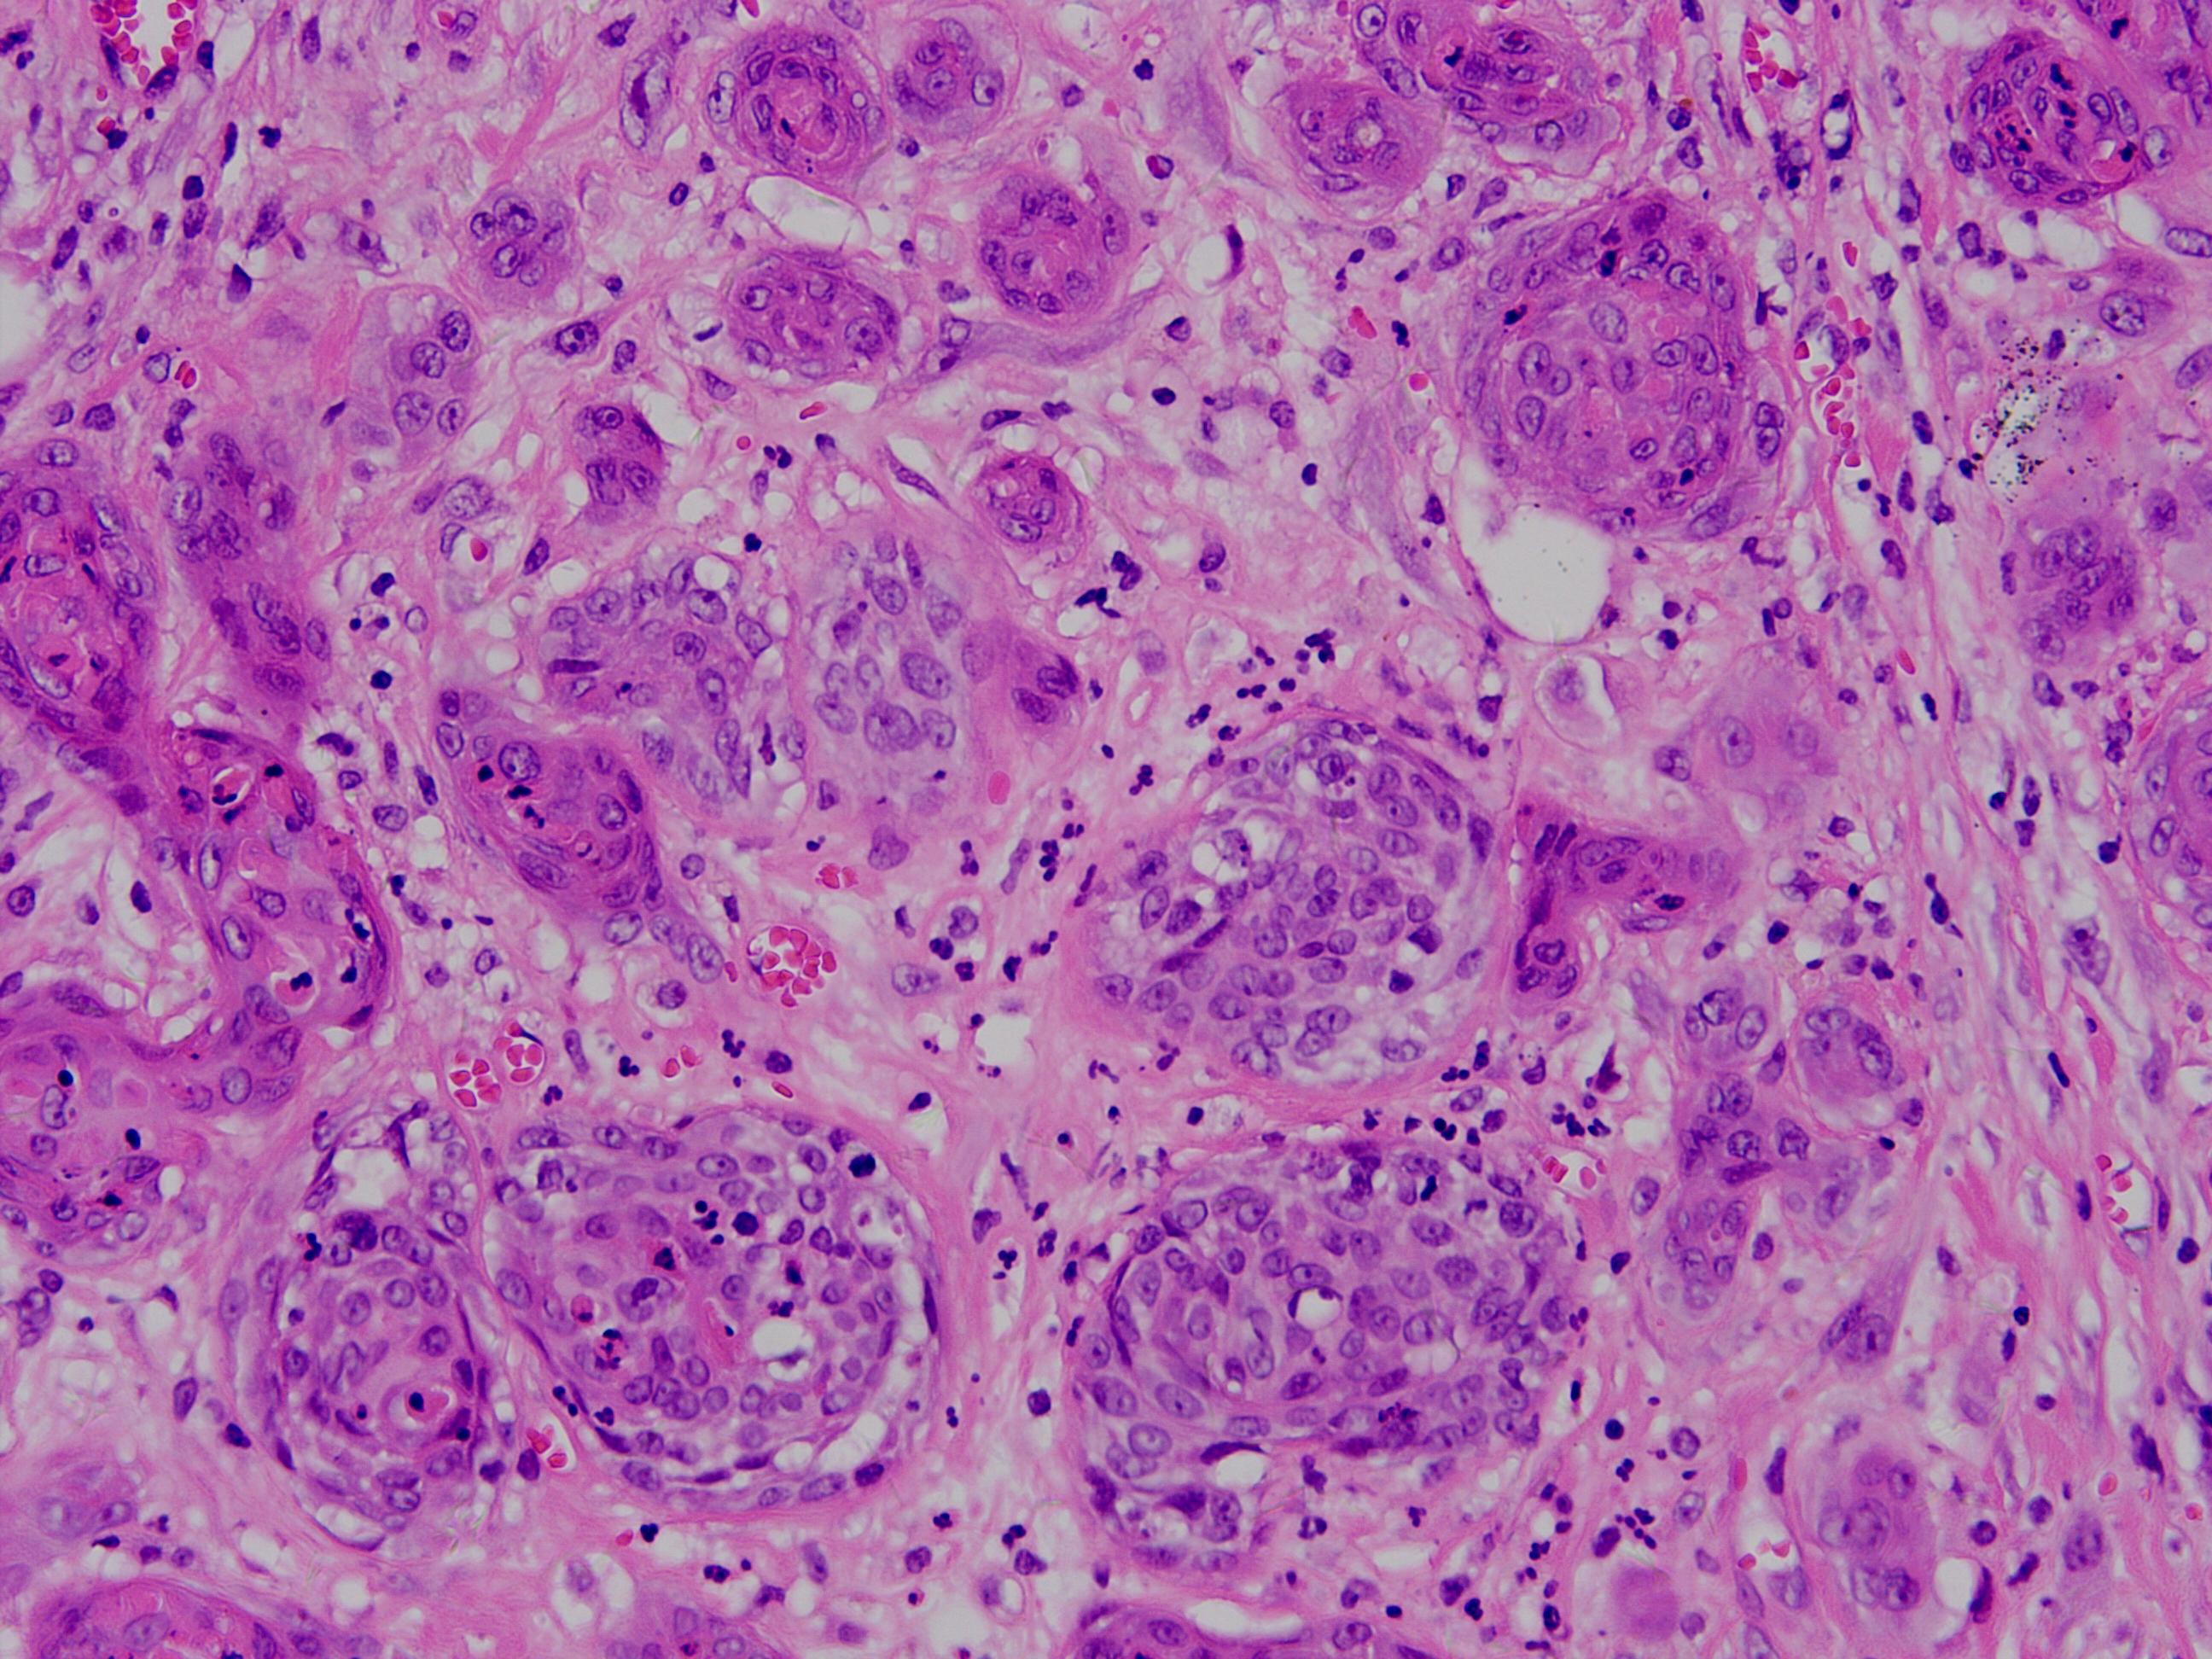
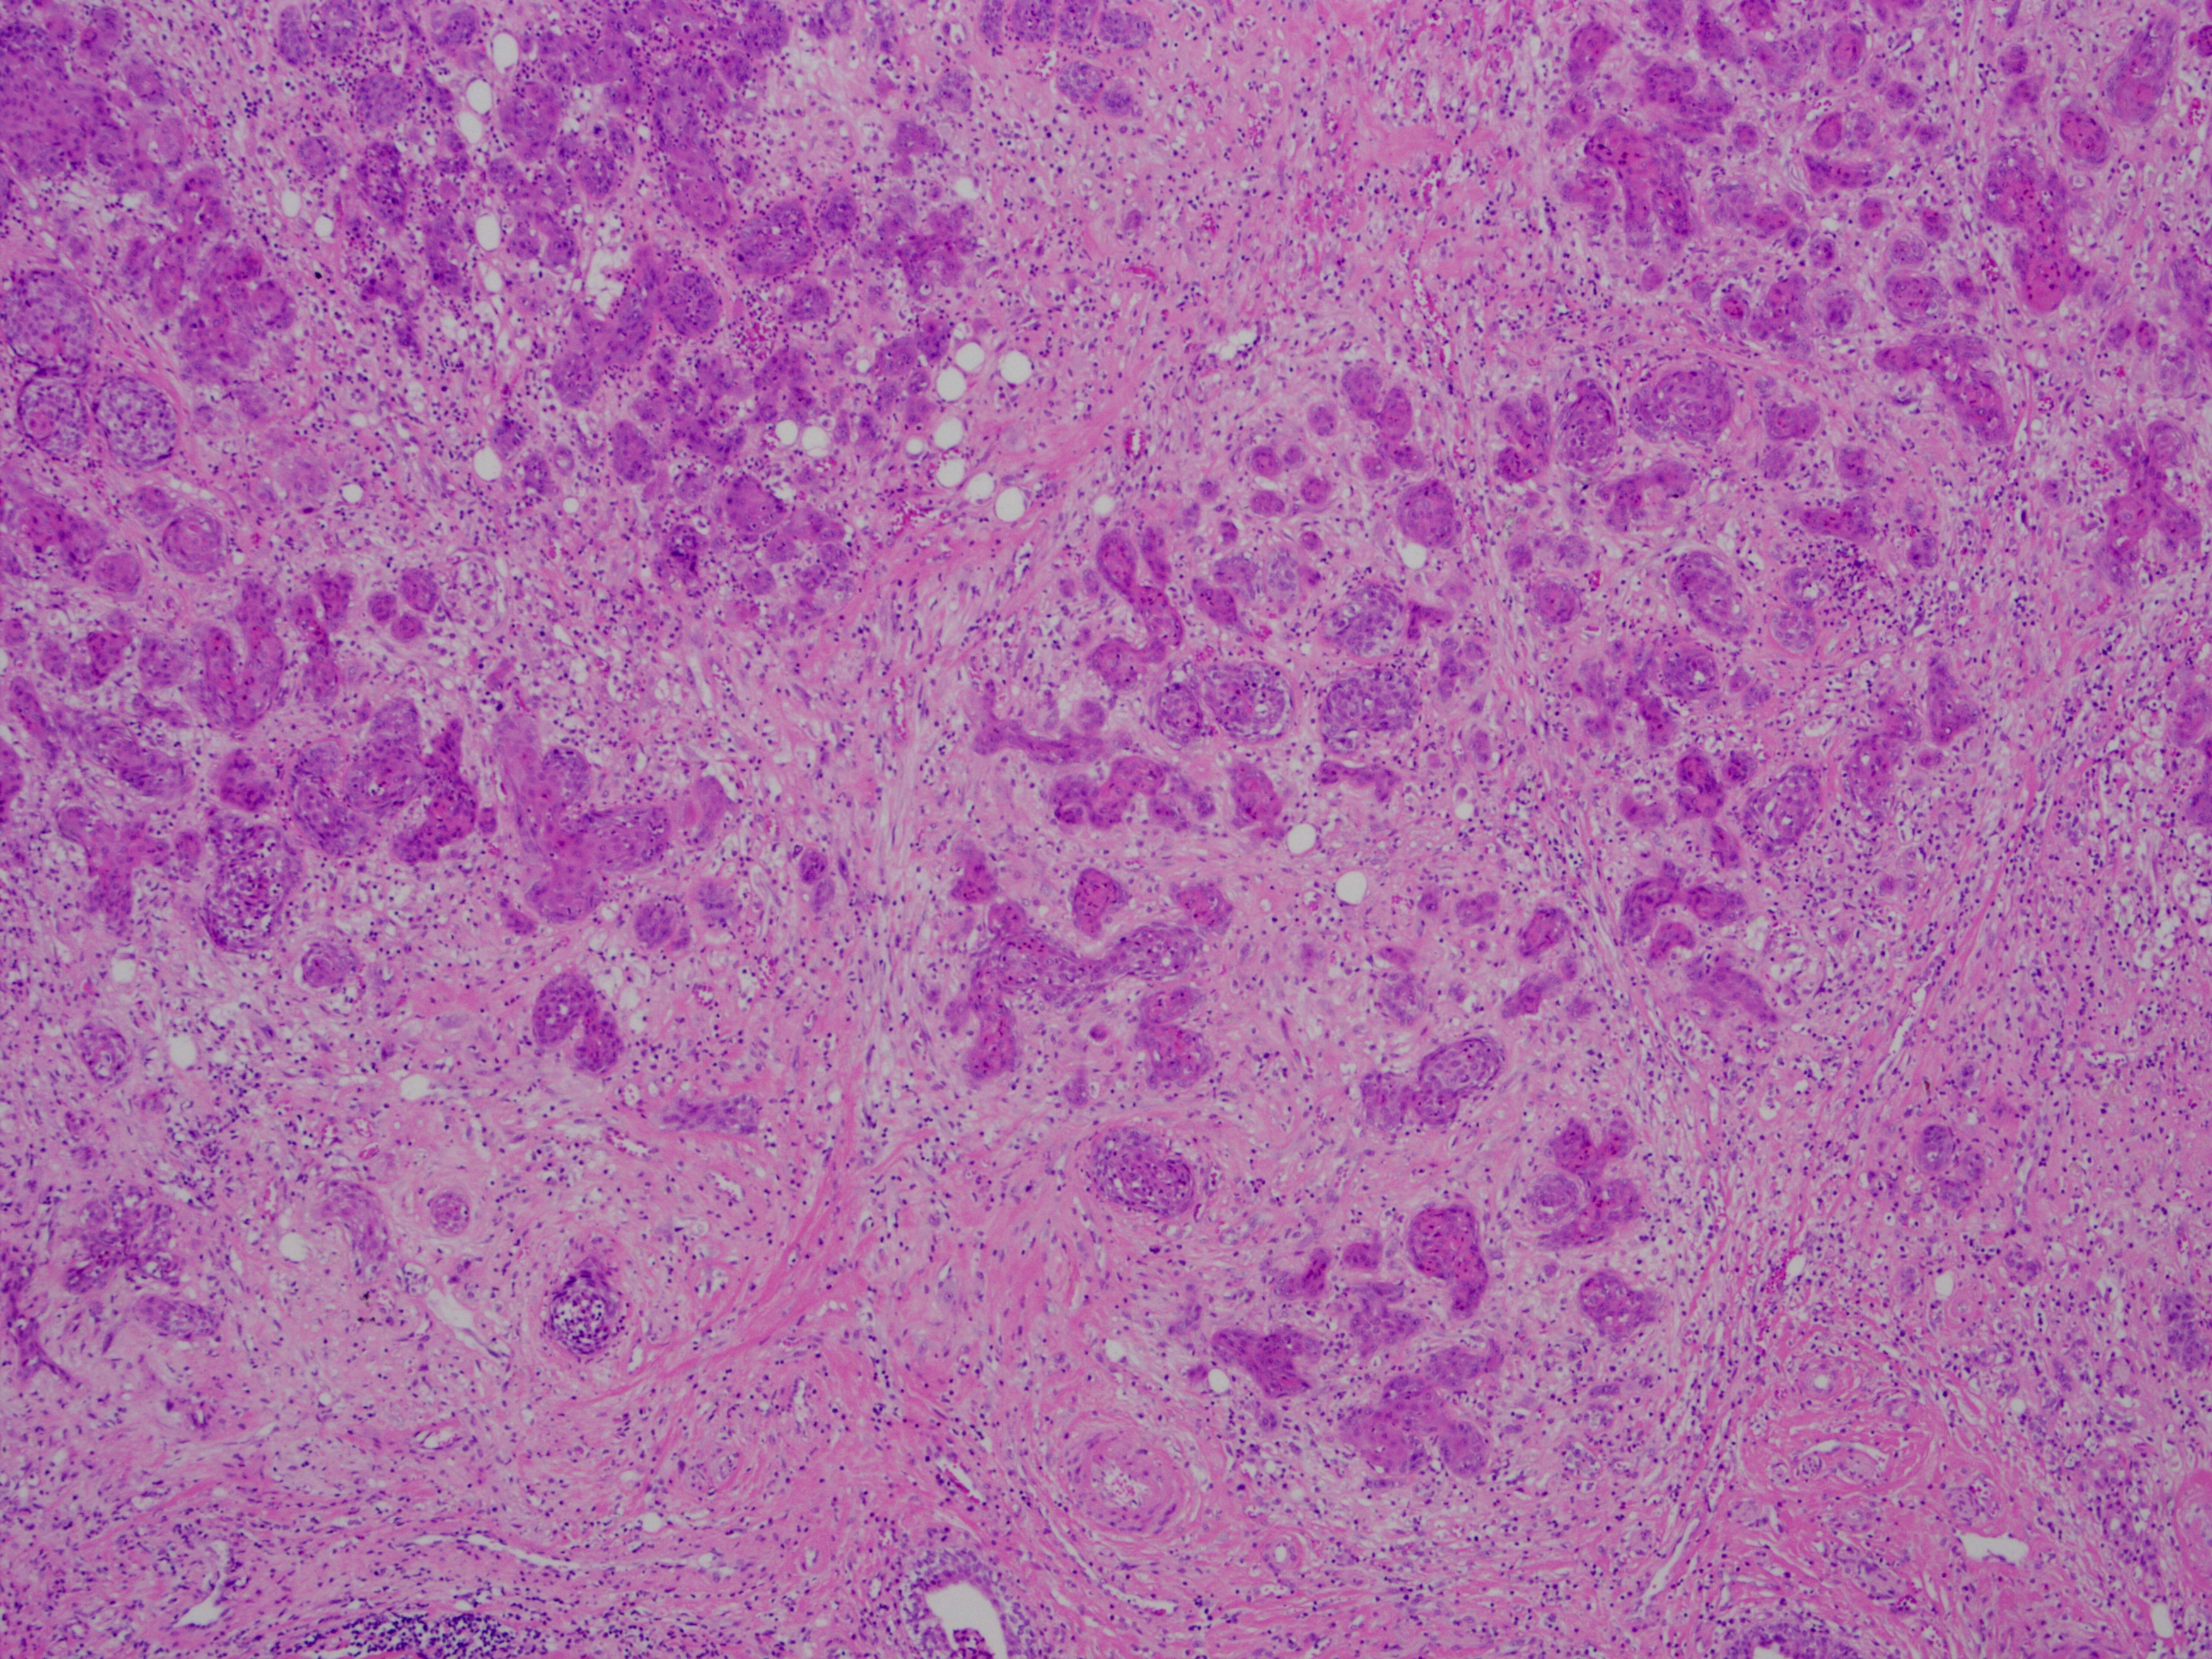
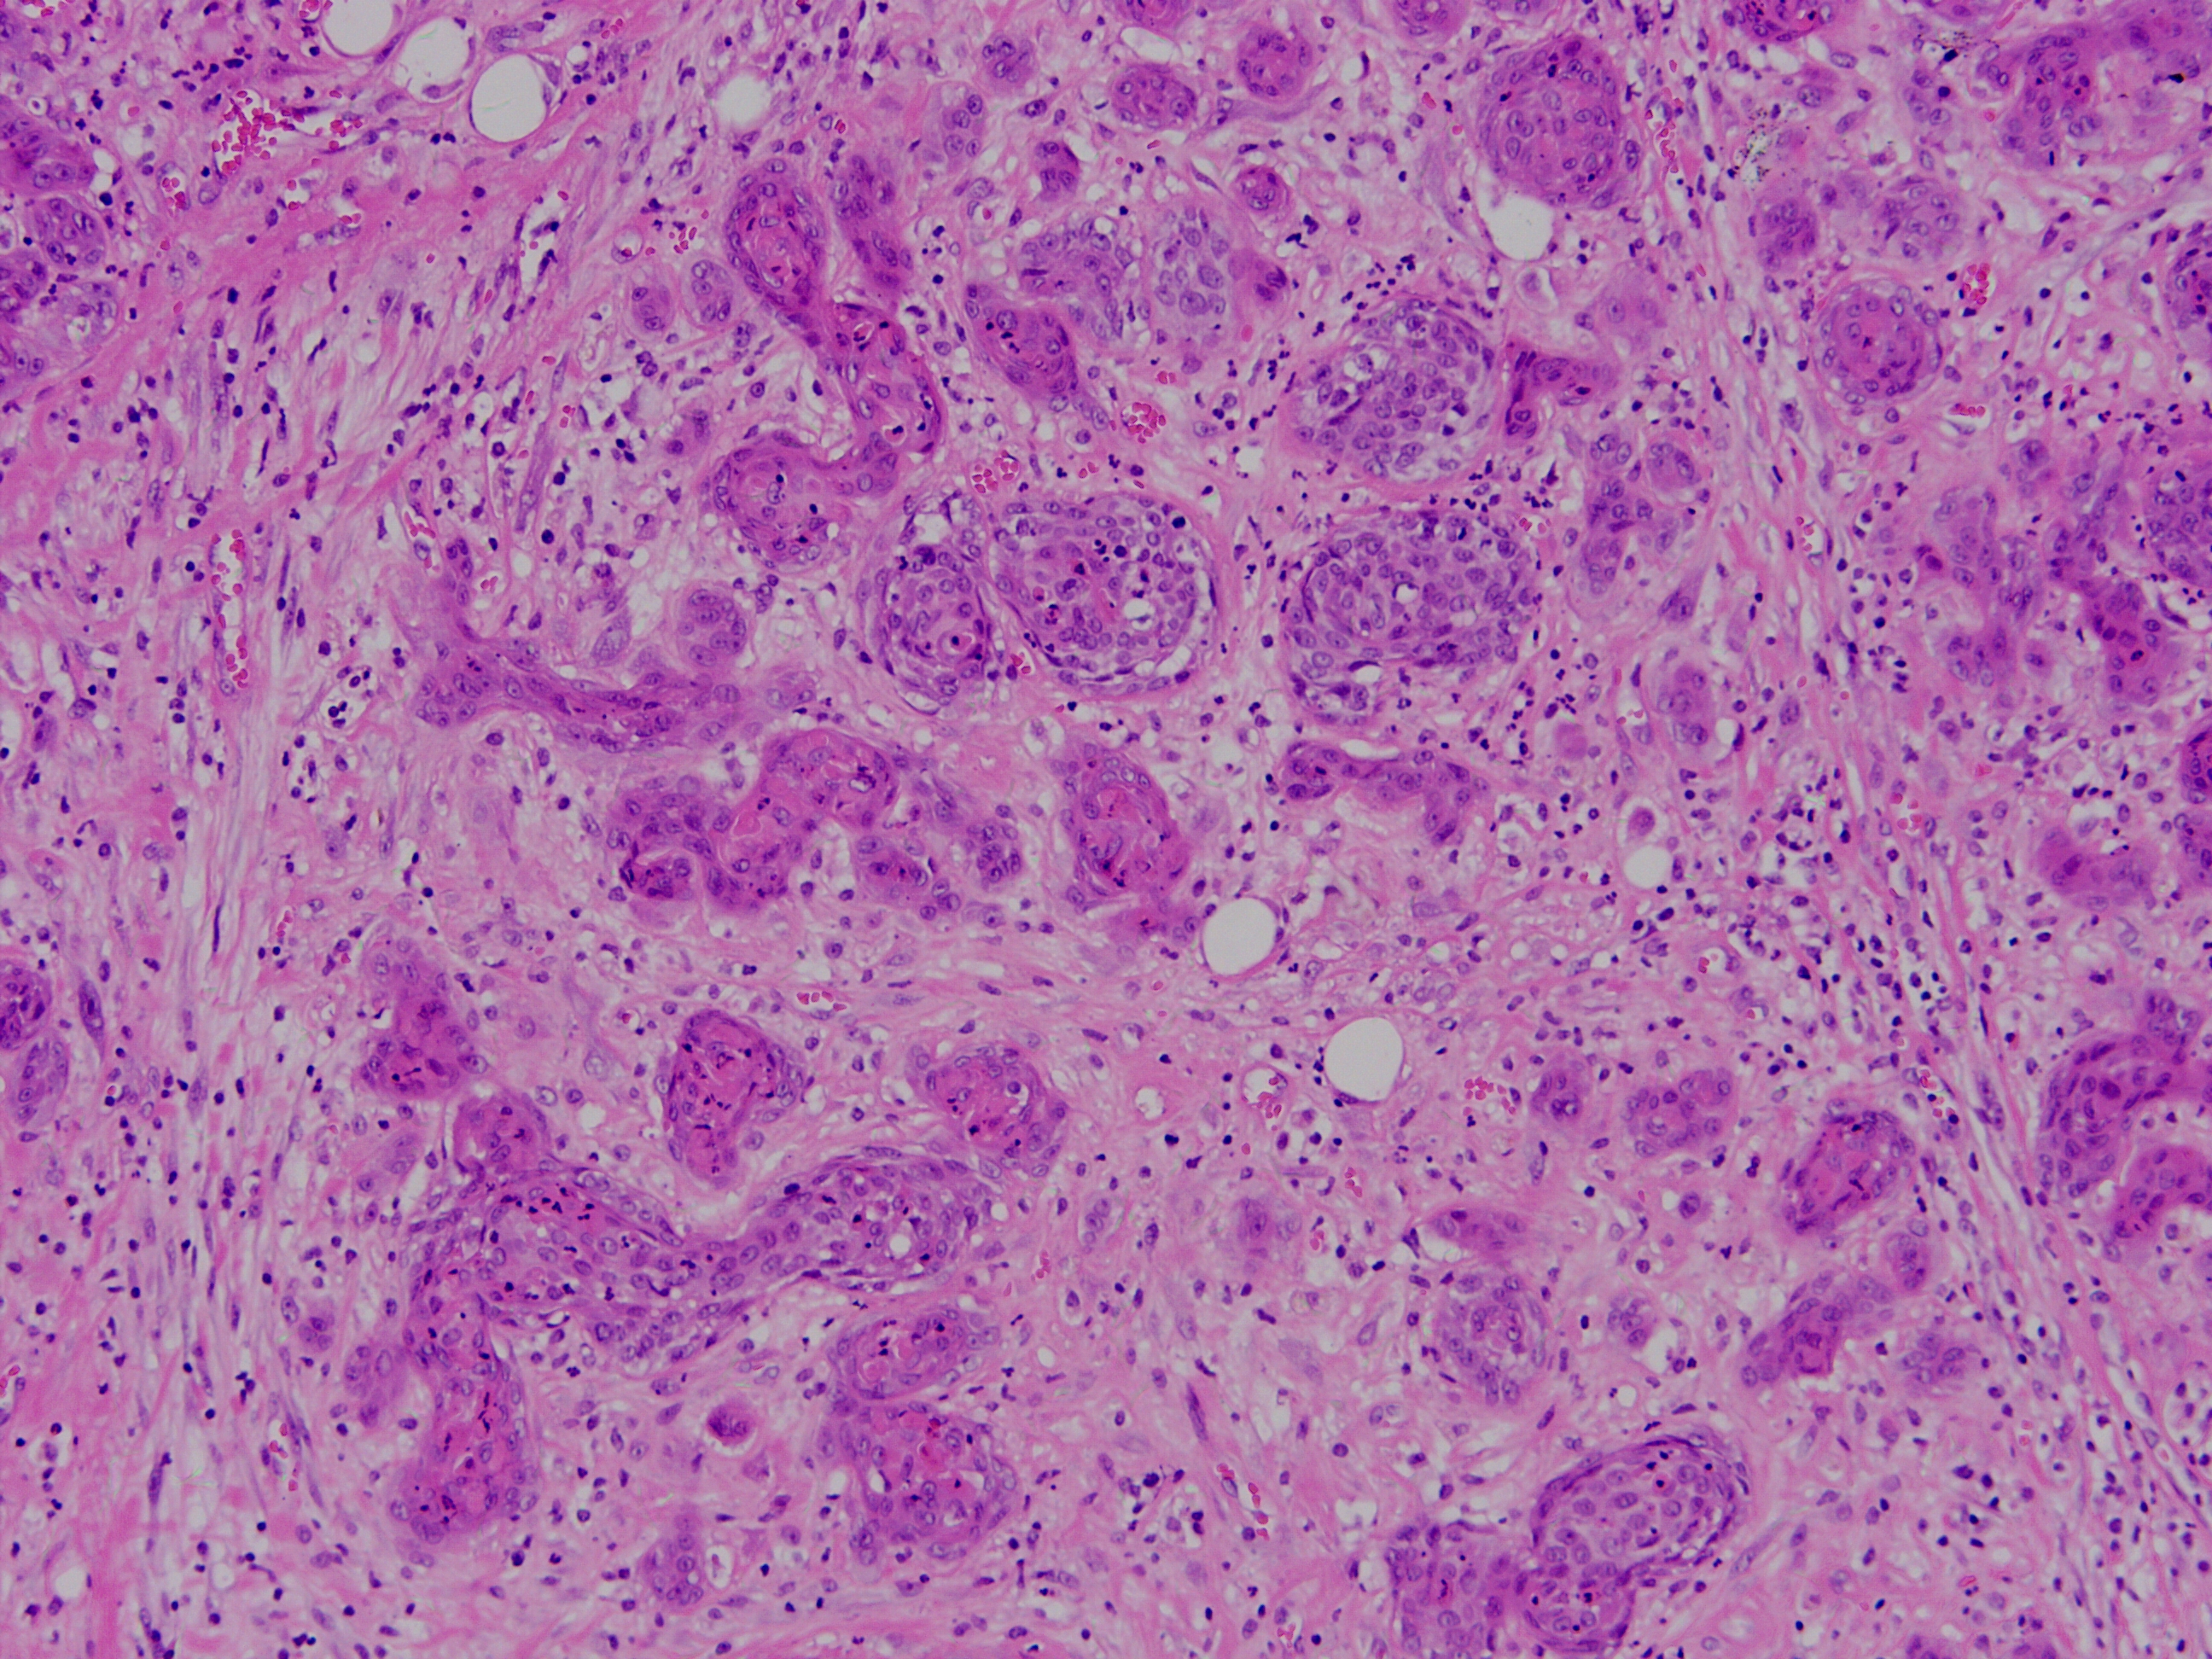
H&E section from the gingiva or jaw showing the lesion at total magnifications of 200×, 40× and 100×, in that order.
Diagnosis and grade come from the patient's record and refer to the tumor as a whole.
The patient's tumor was reported as oral squamous cell carcinoma, well differentiated.